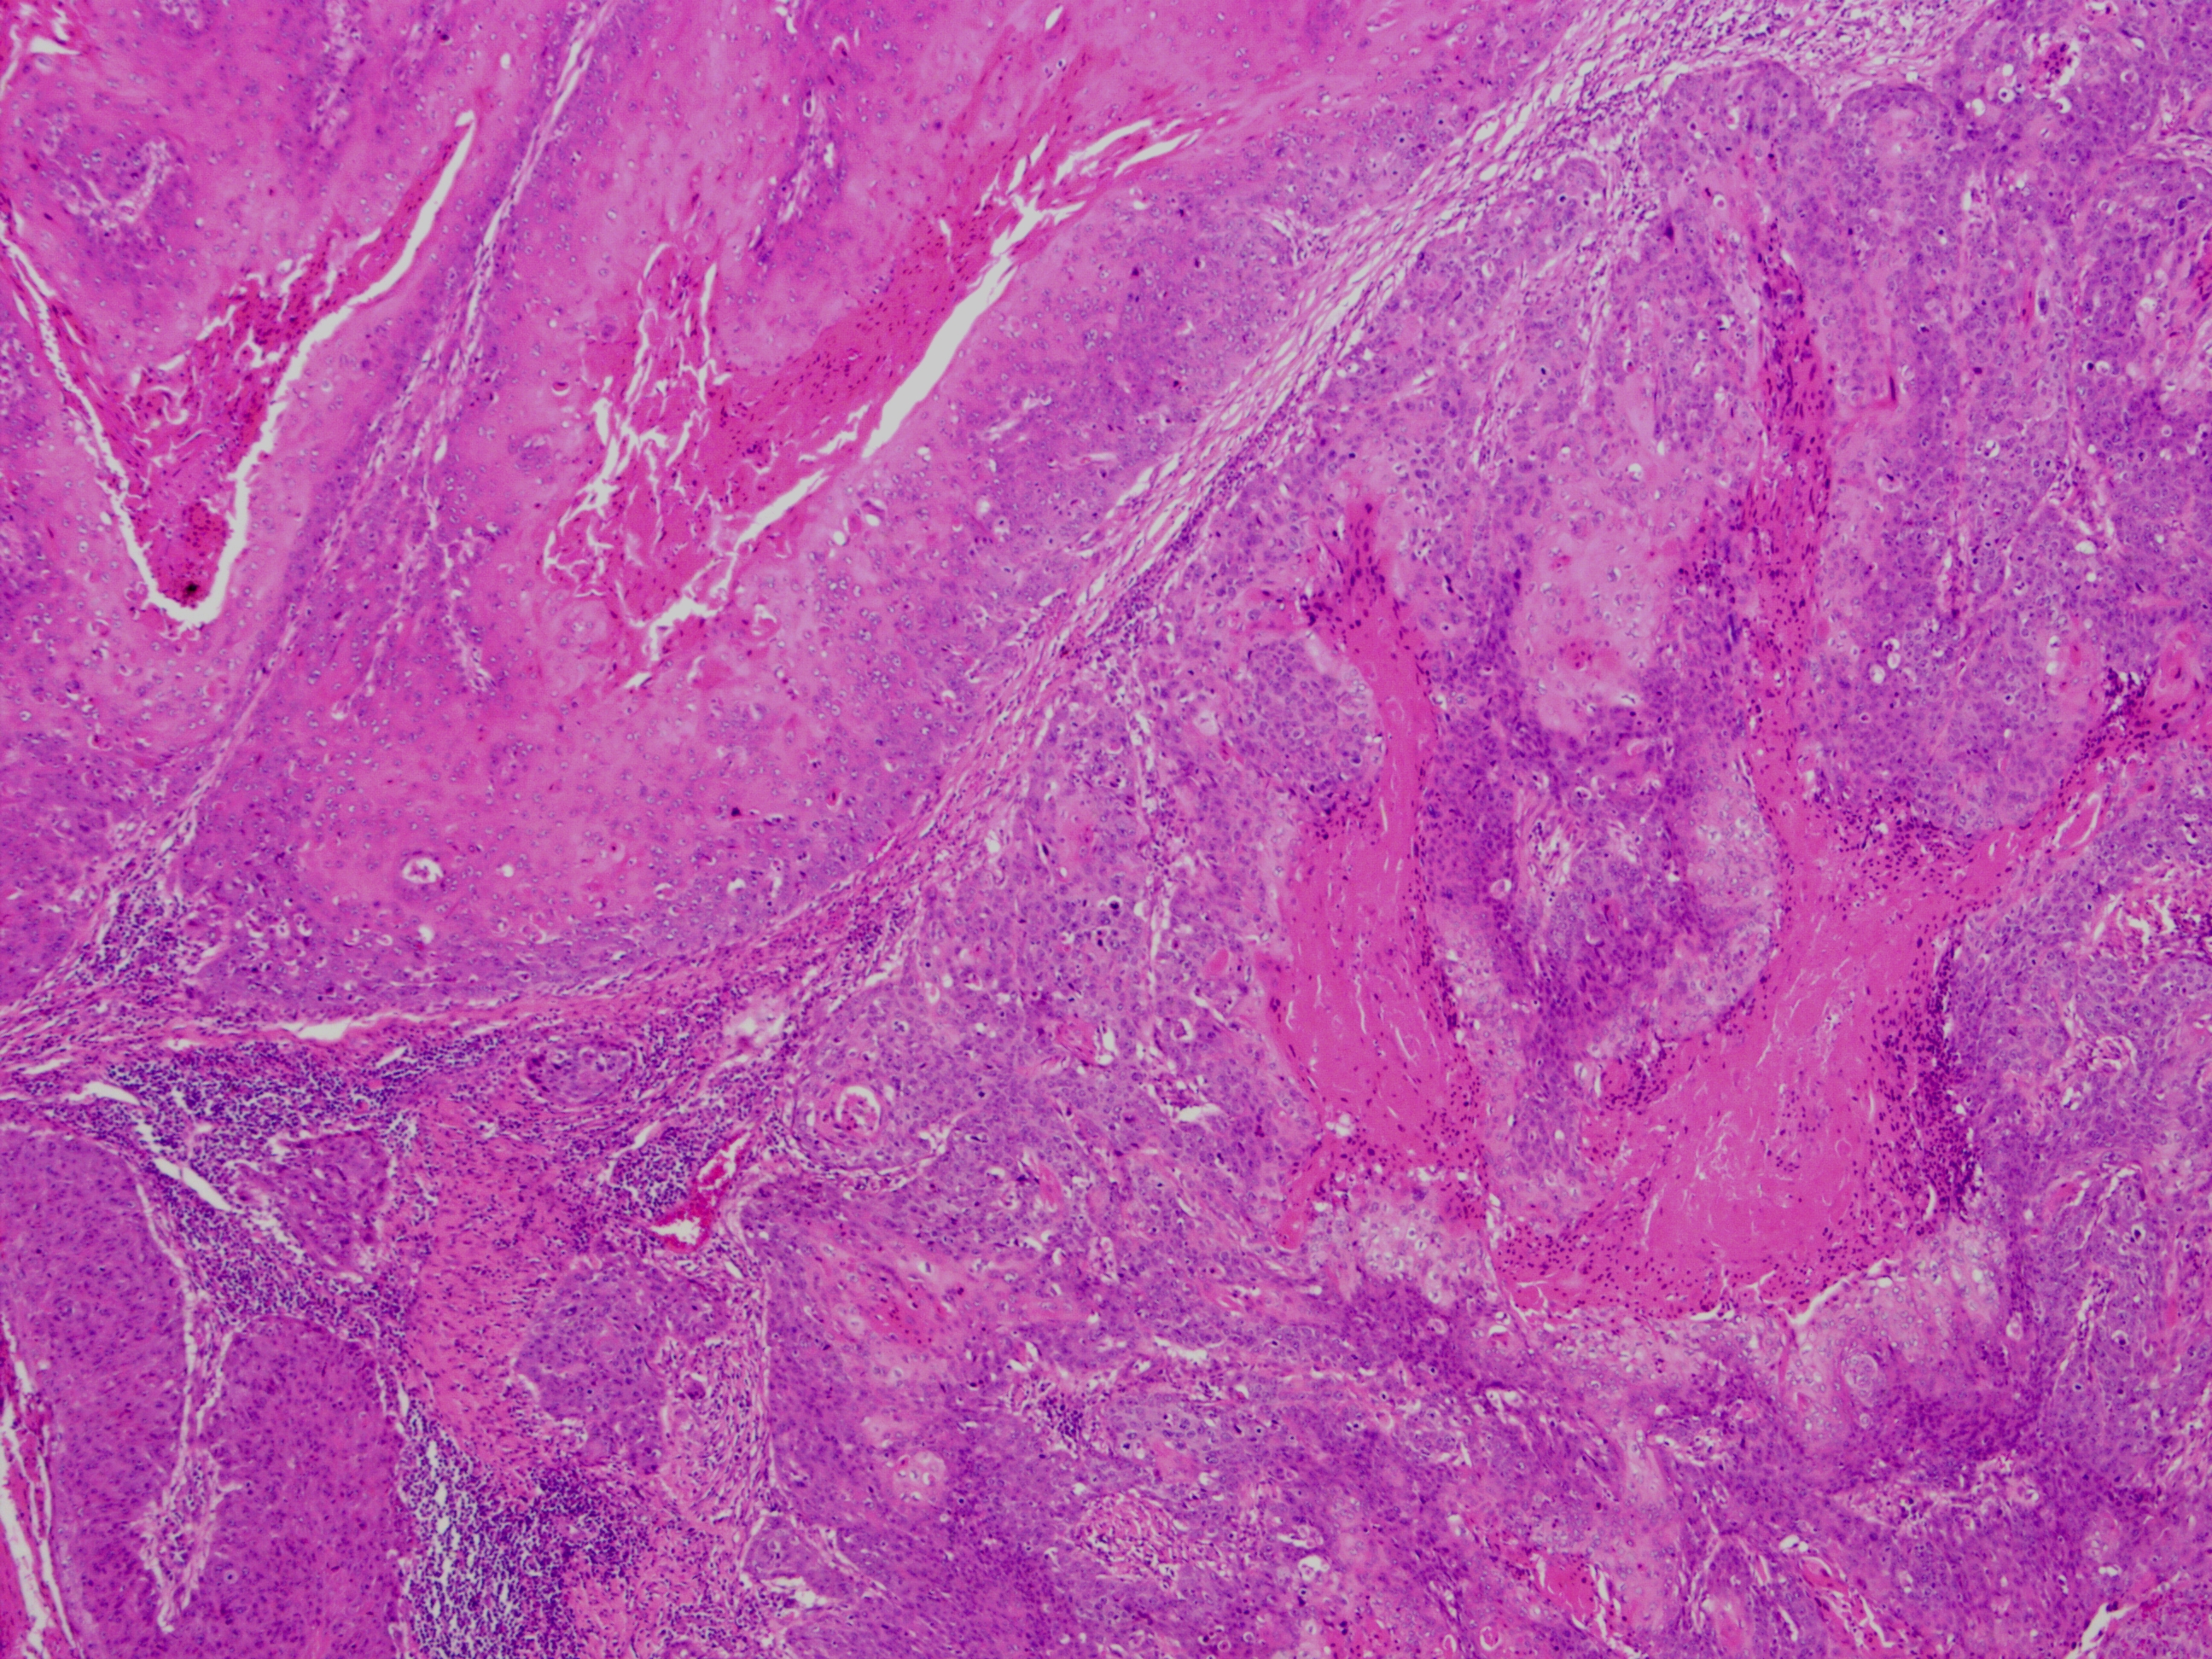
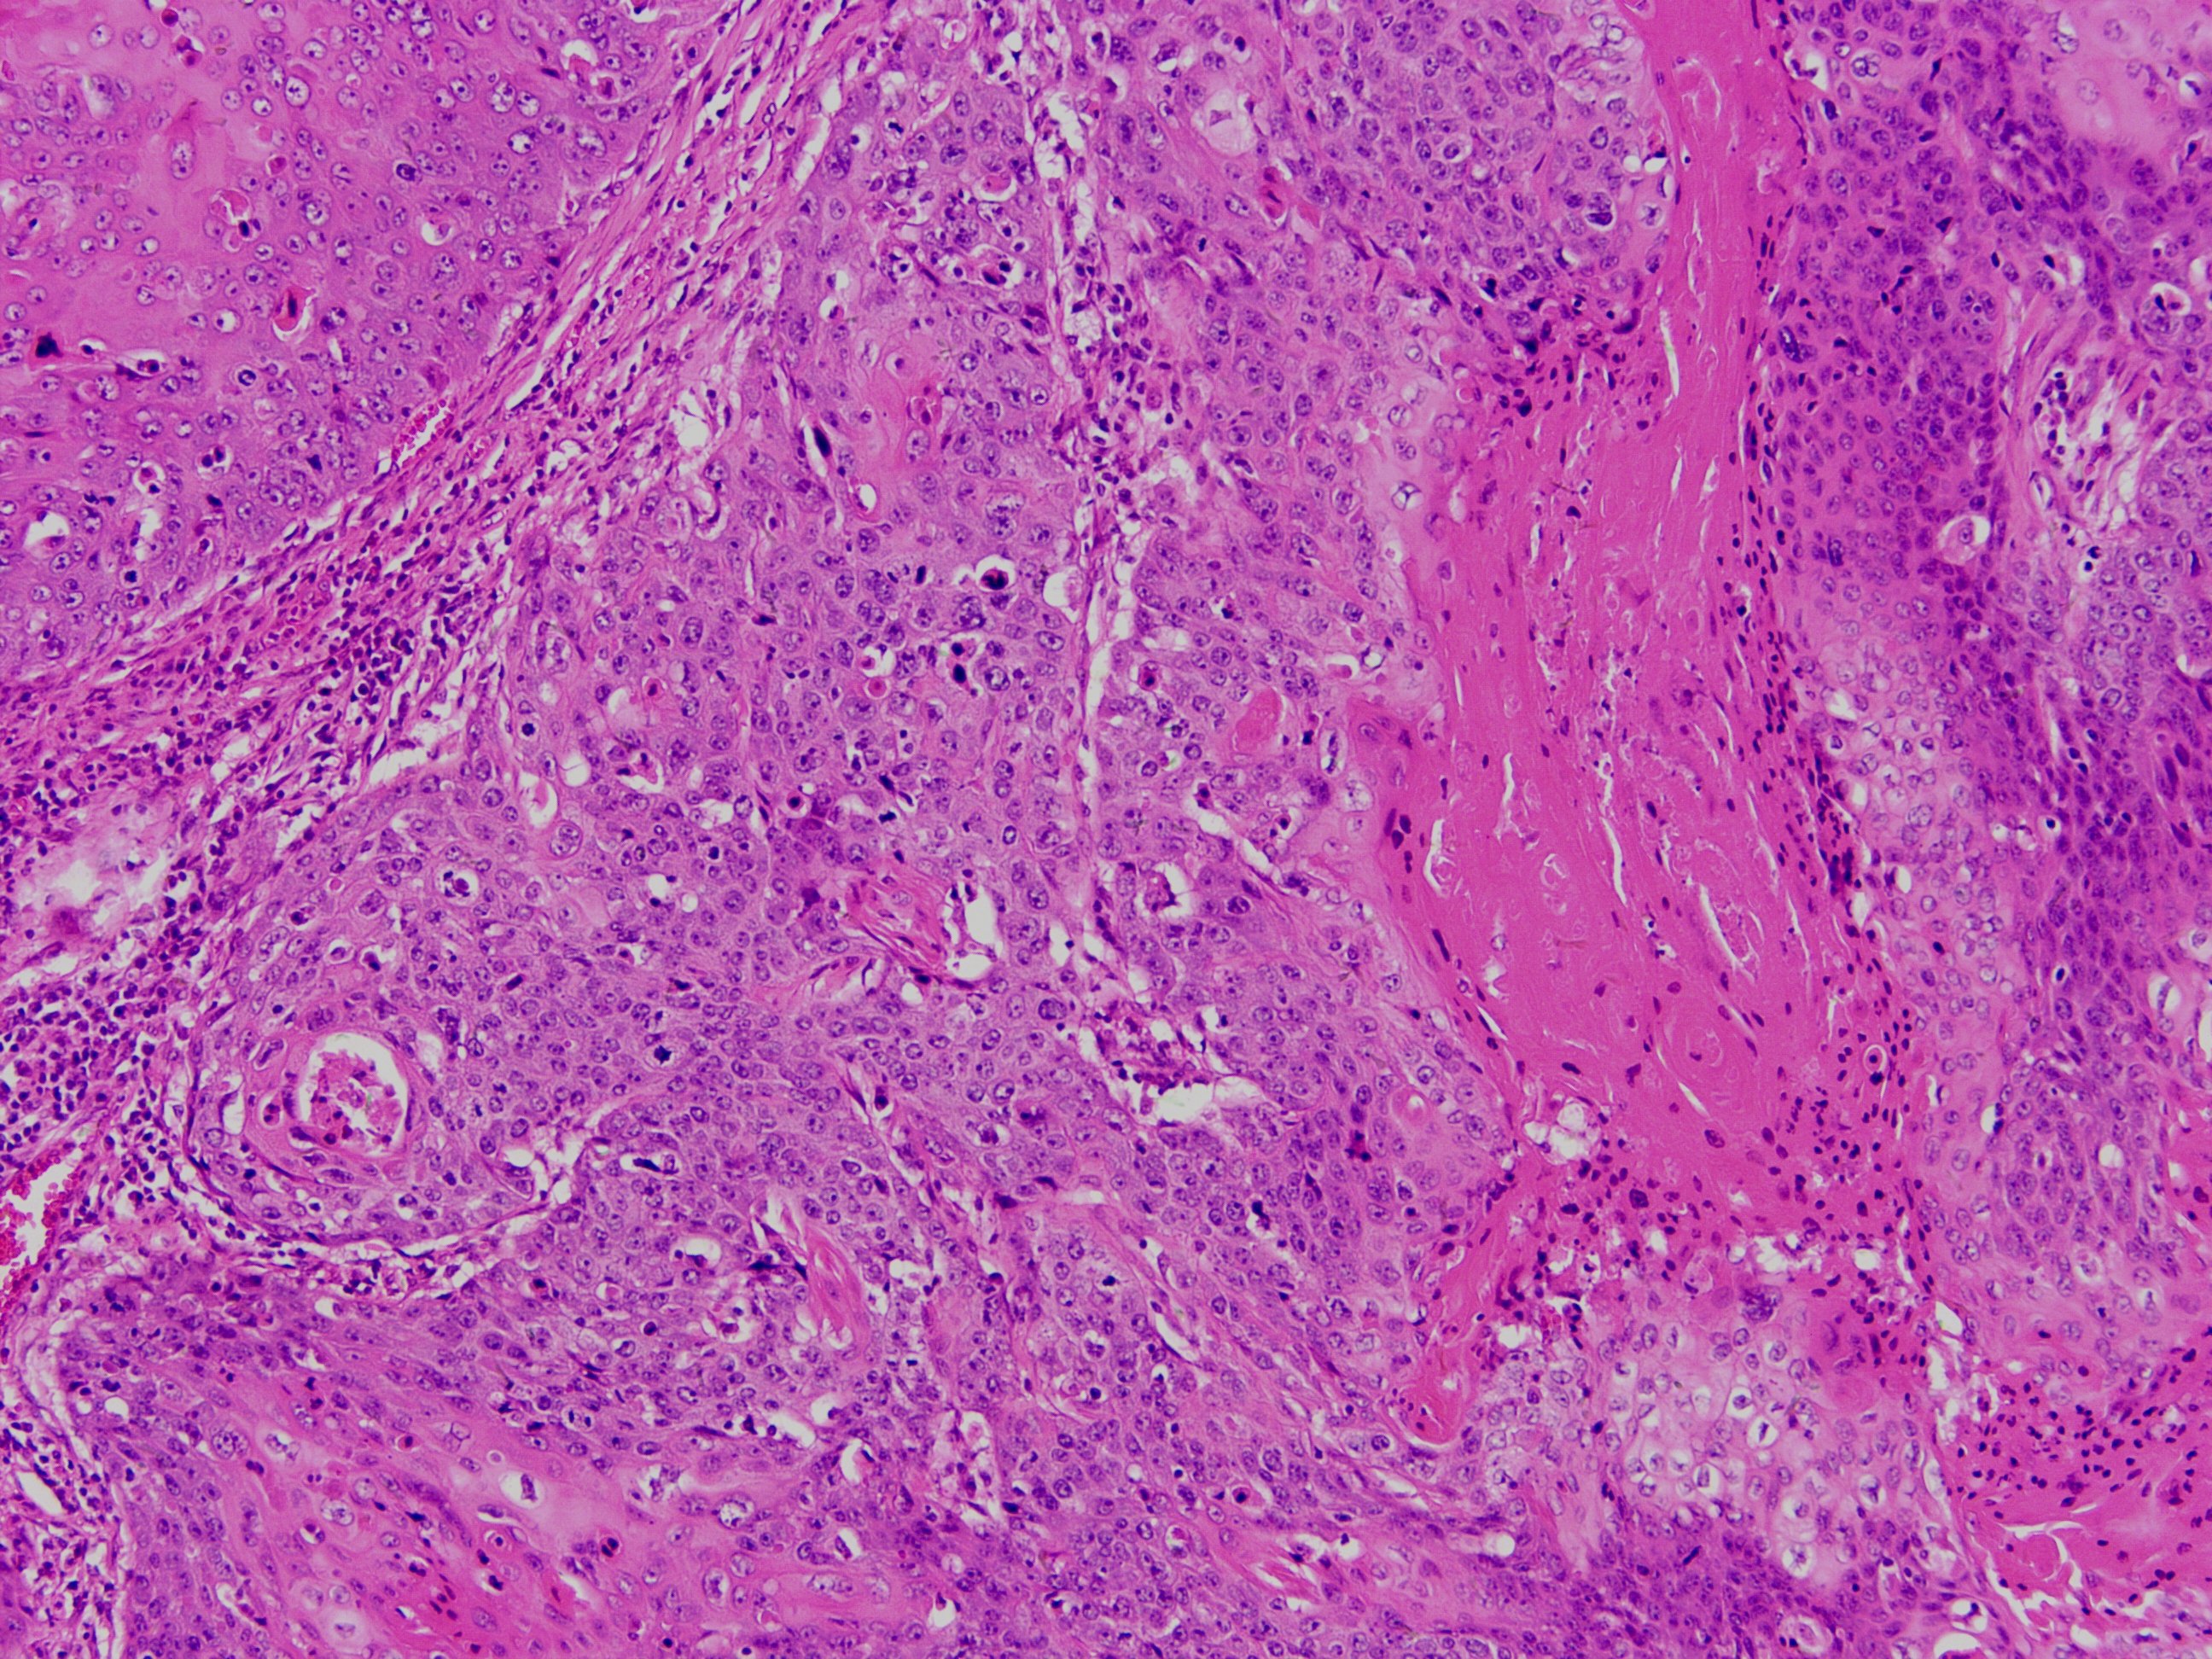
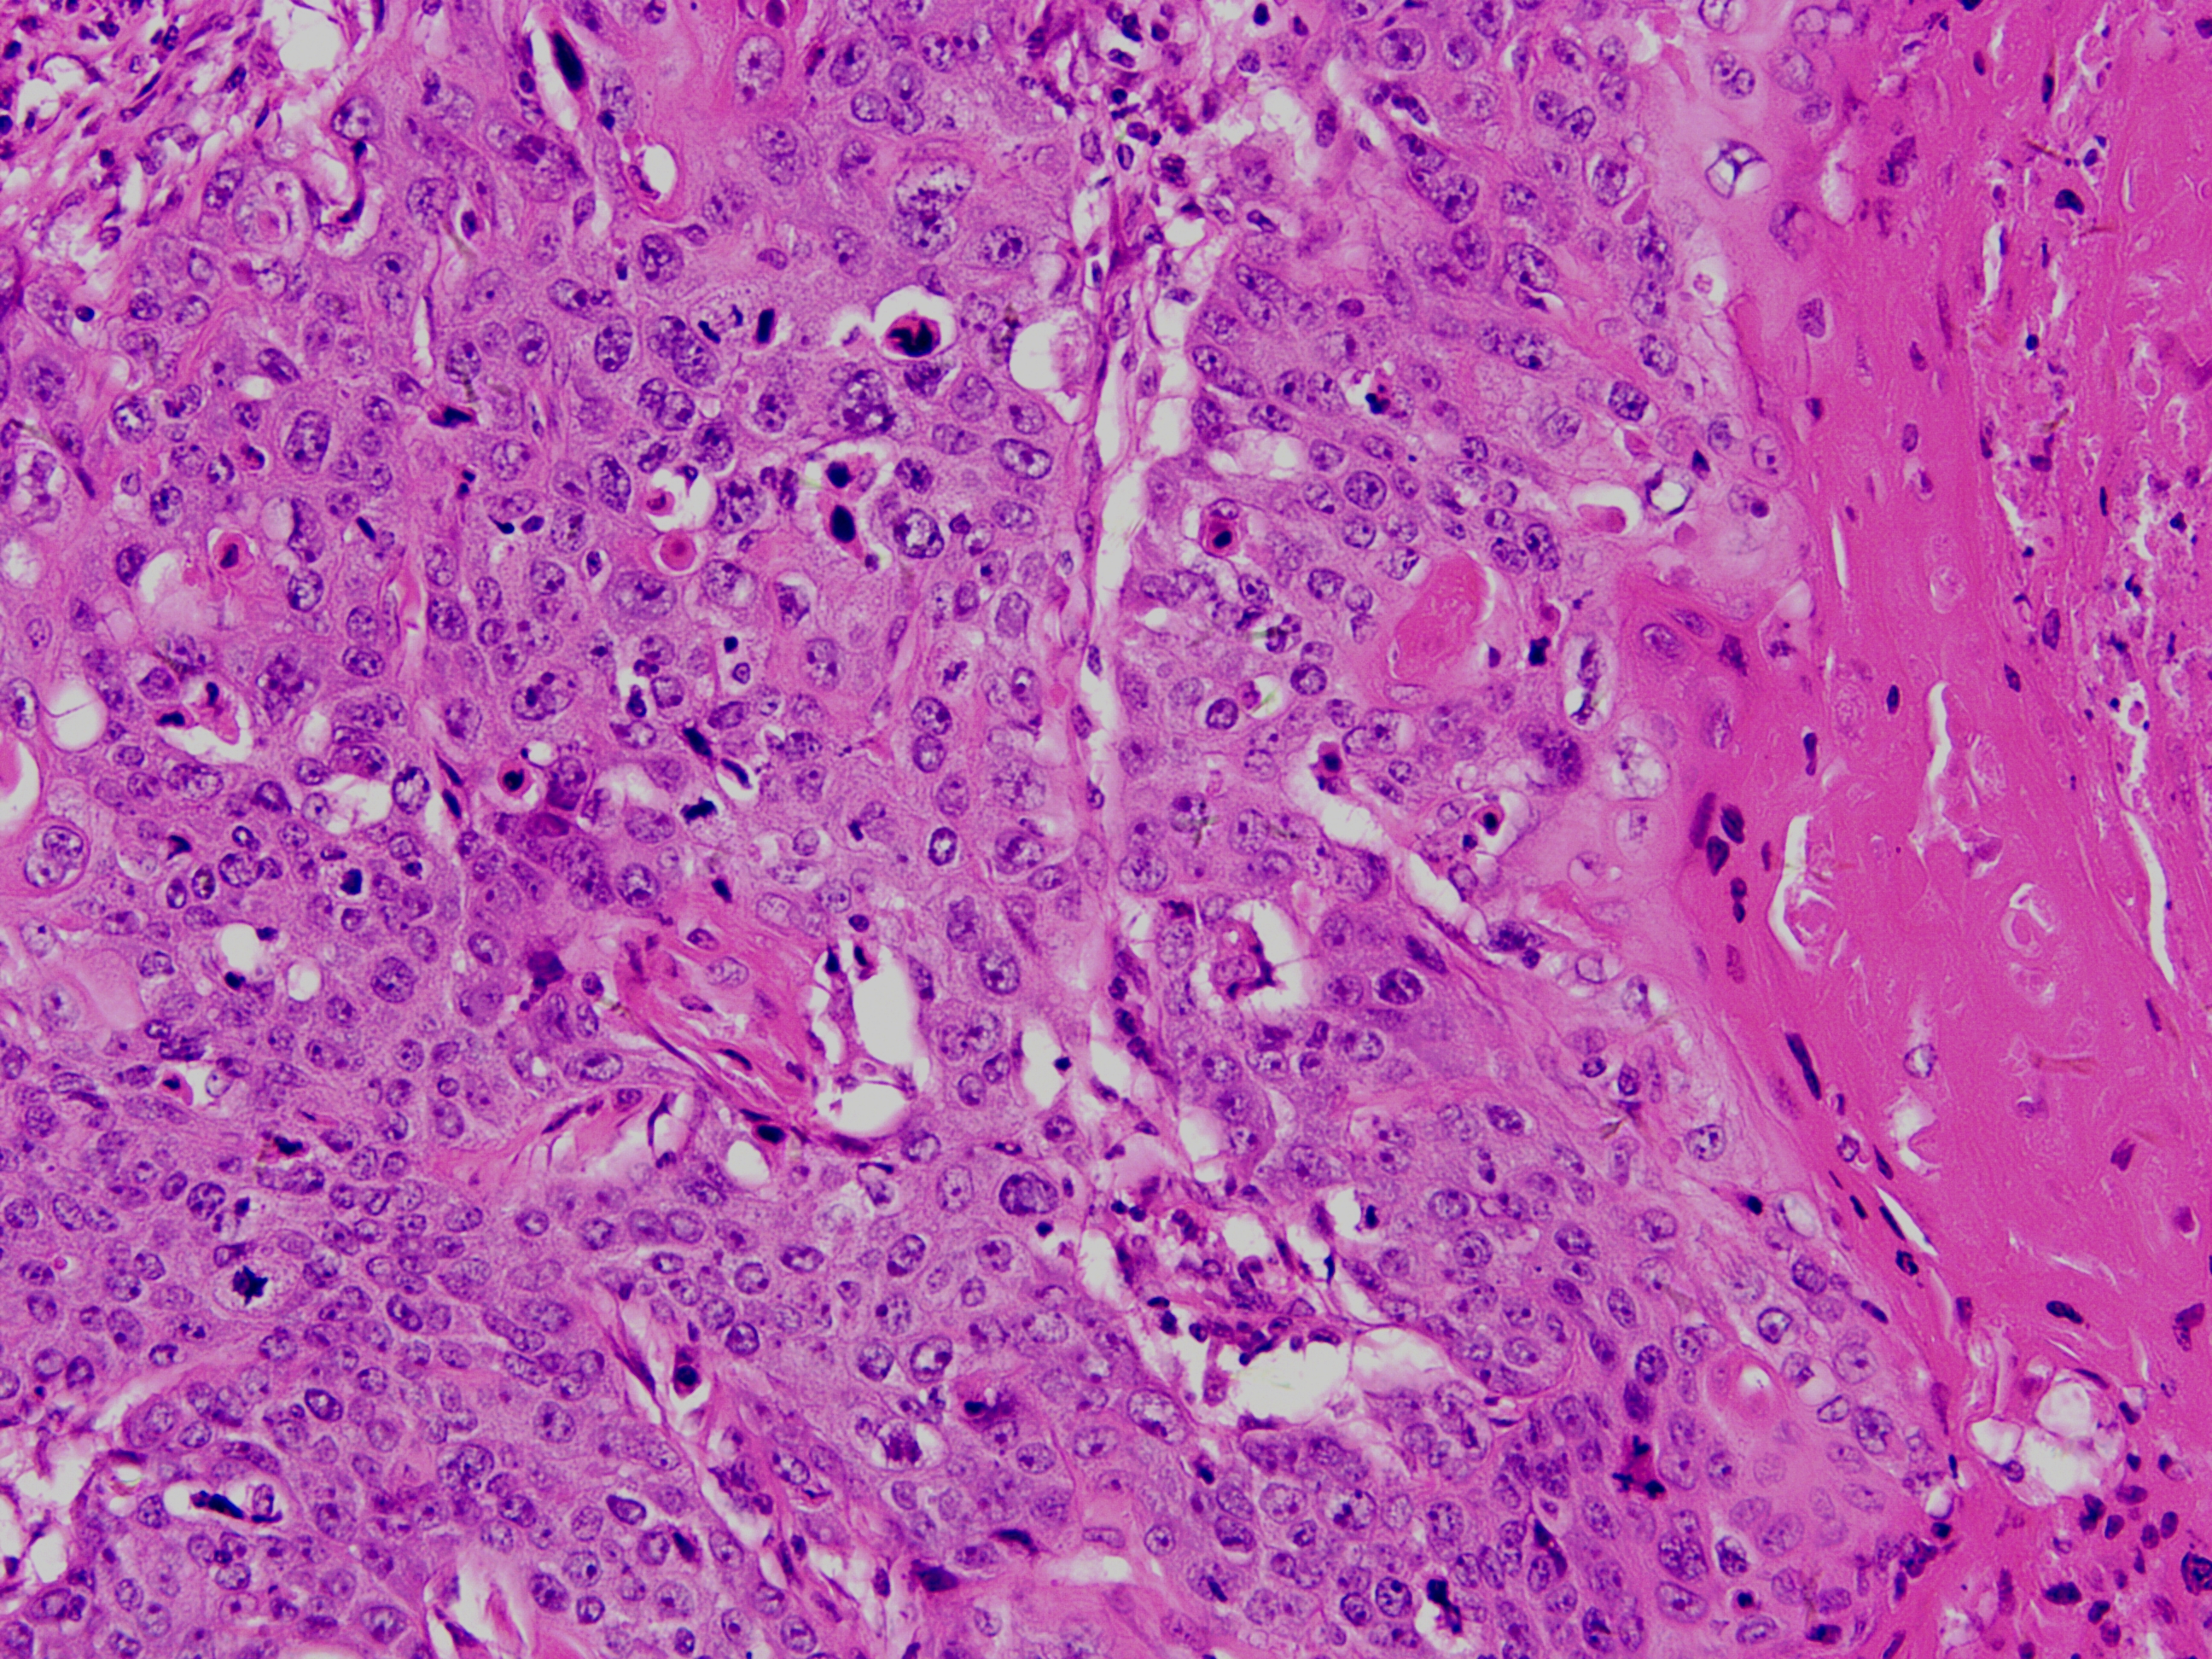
Hematoxylin and eosin section from the gingiva or jaw, with the tumor core photographed through the microscope at ×40, ×100 and ×200, in that order.
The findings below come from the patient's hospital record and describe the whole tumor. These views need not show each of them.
Pathology gave a diagnosis of squamous cell carcinoma (SCC), moderately differentiated. The record shows no perineural invasion, vascular invasion or regional lymph node metastasis. The surgical margin was clear of tumor.